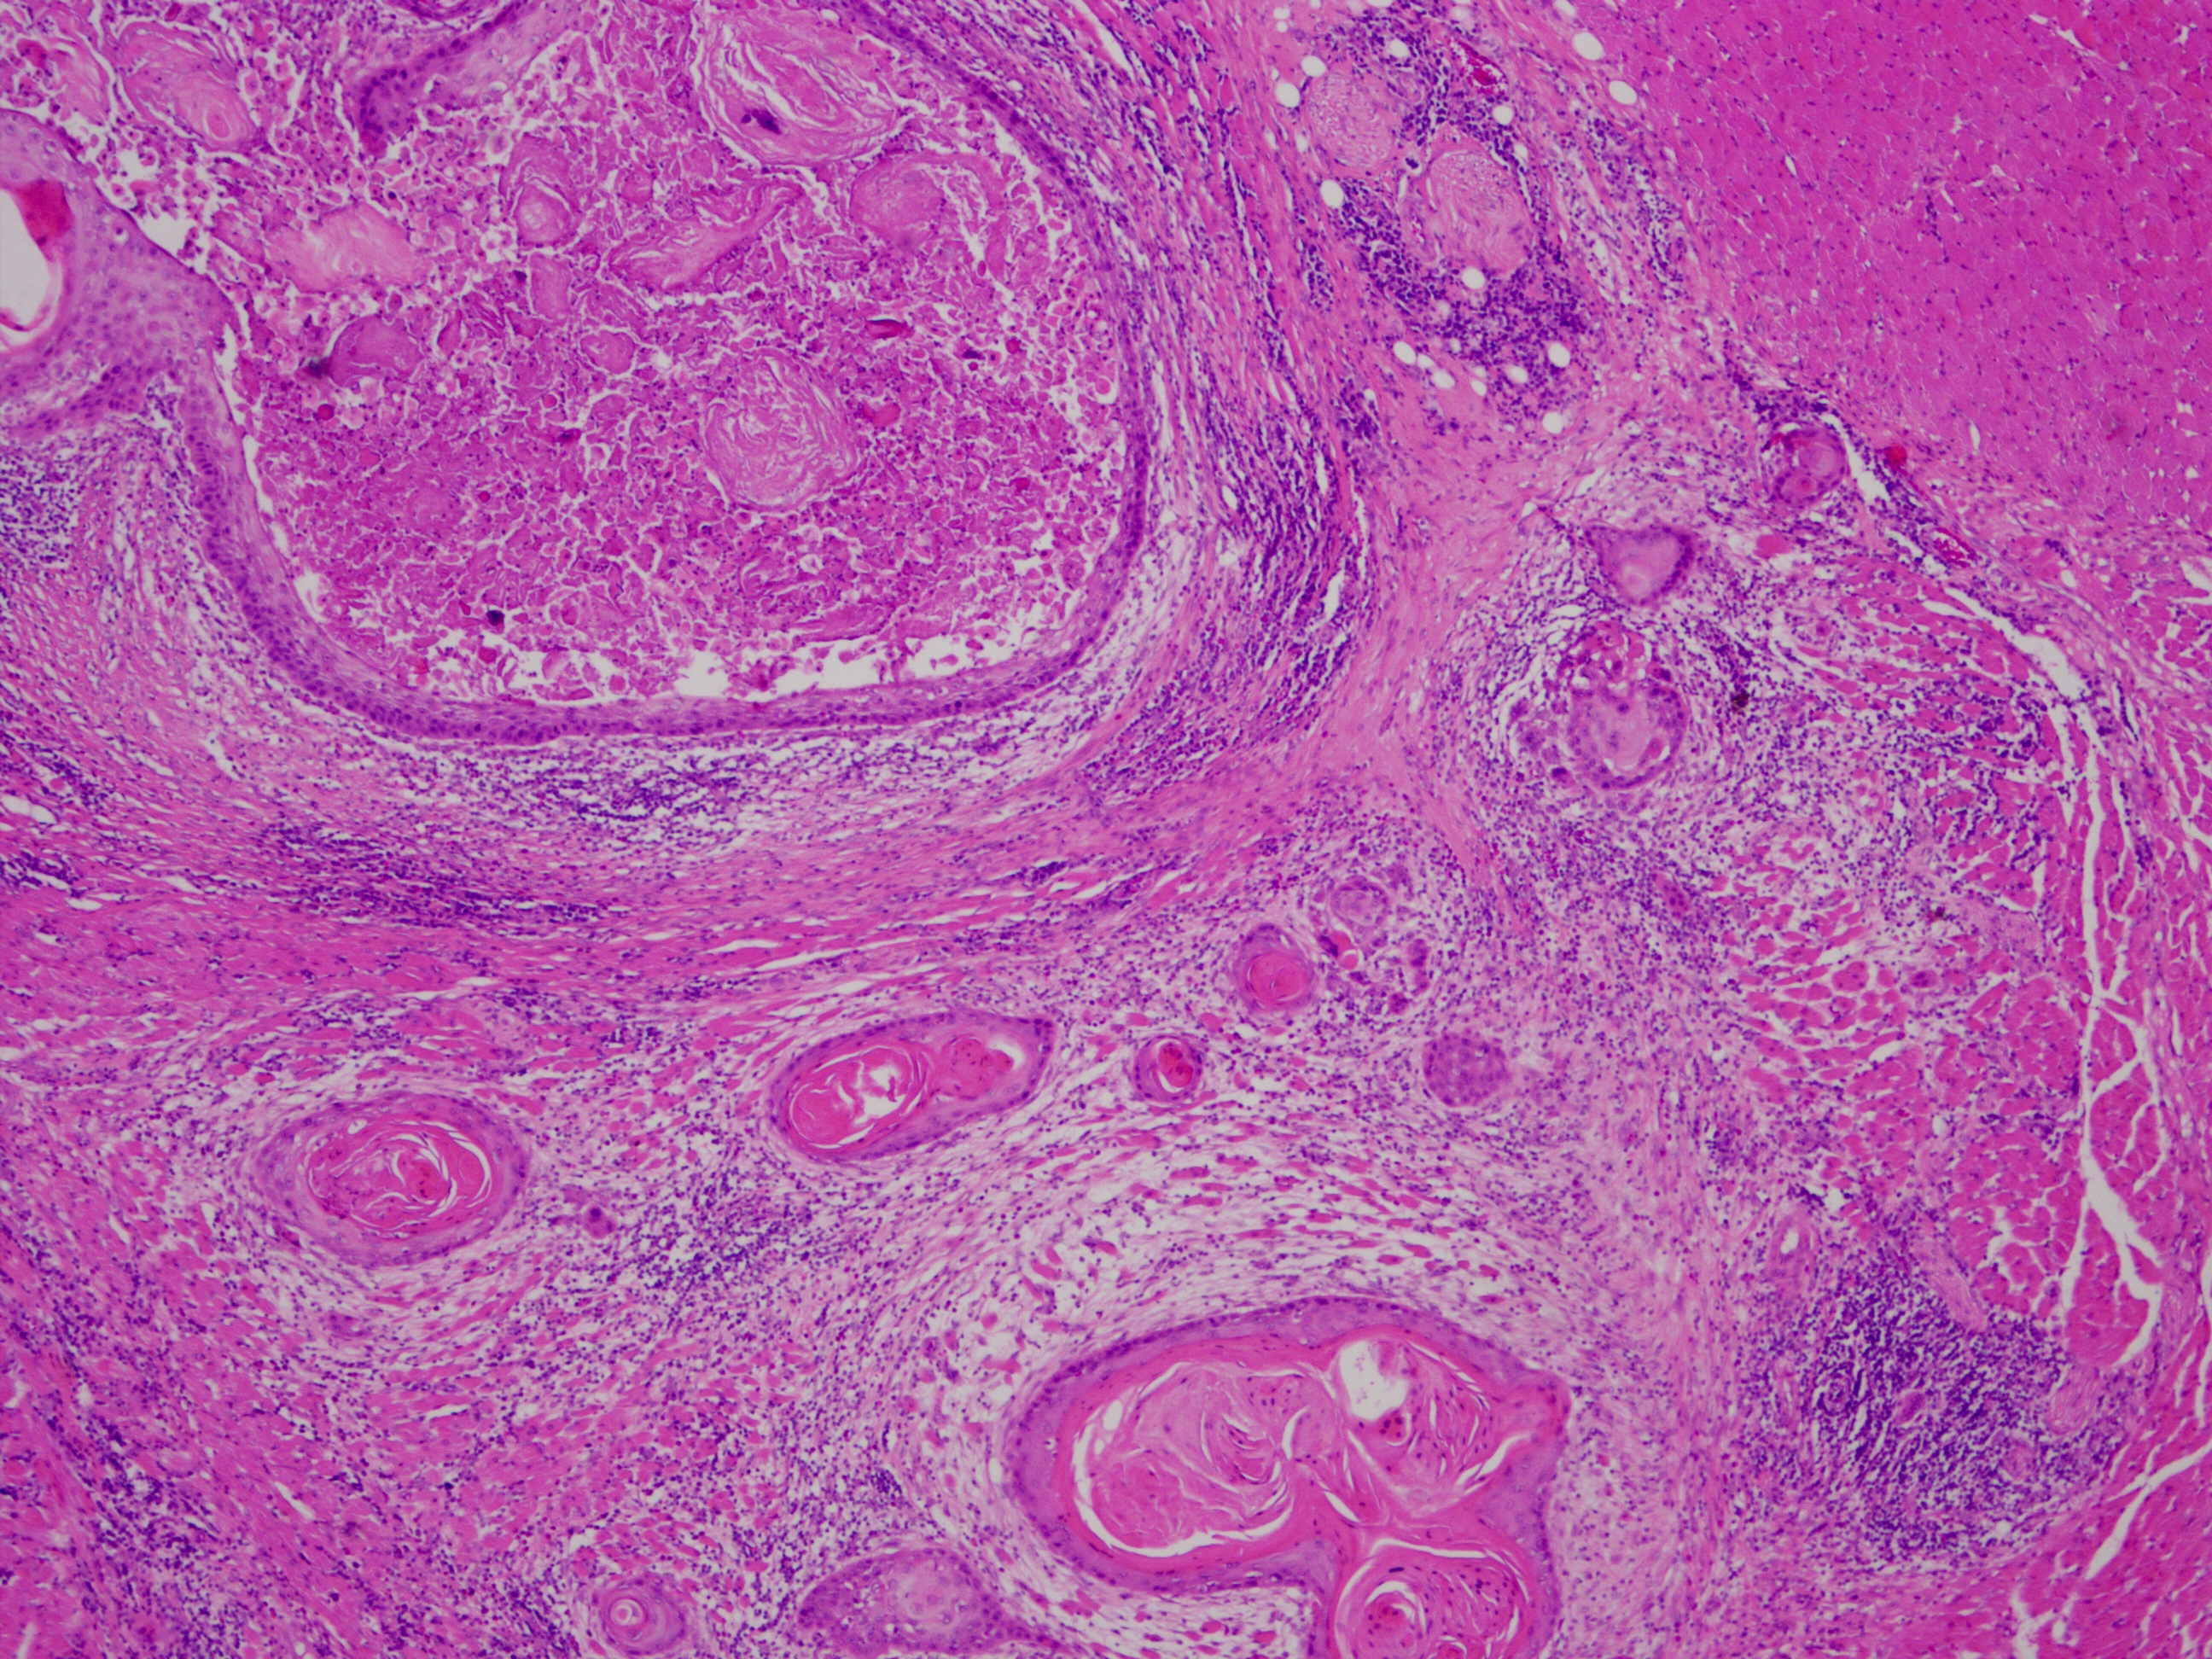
Figure 1. H&E, original magnification x40.
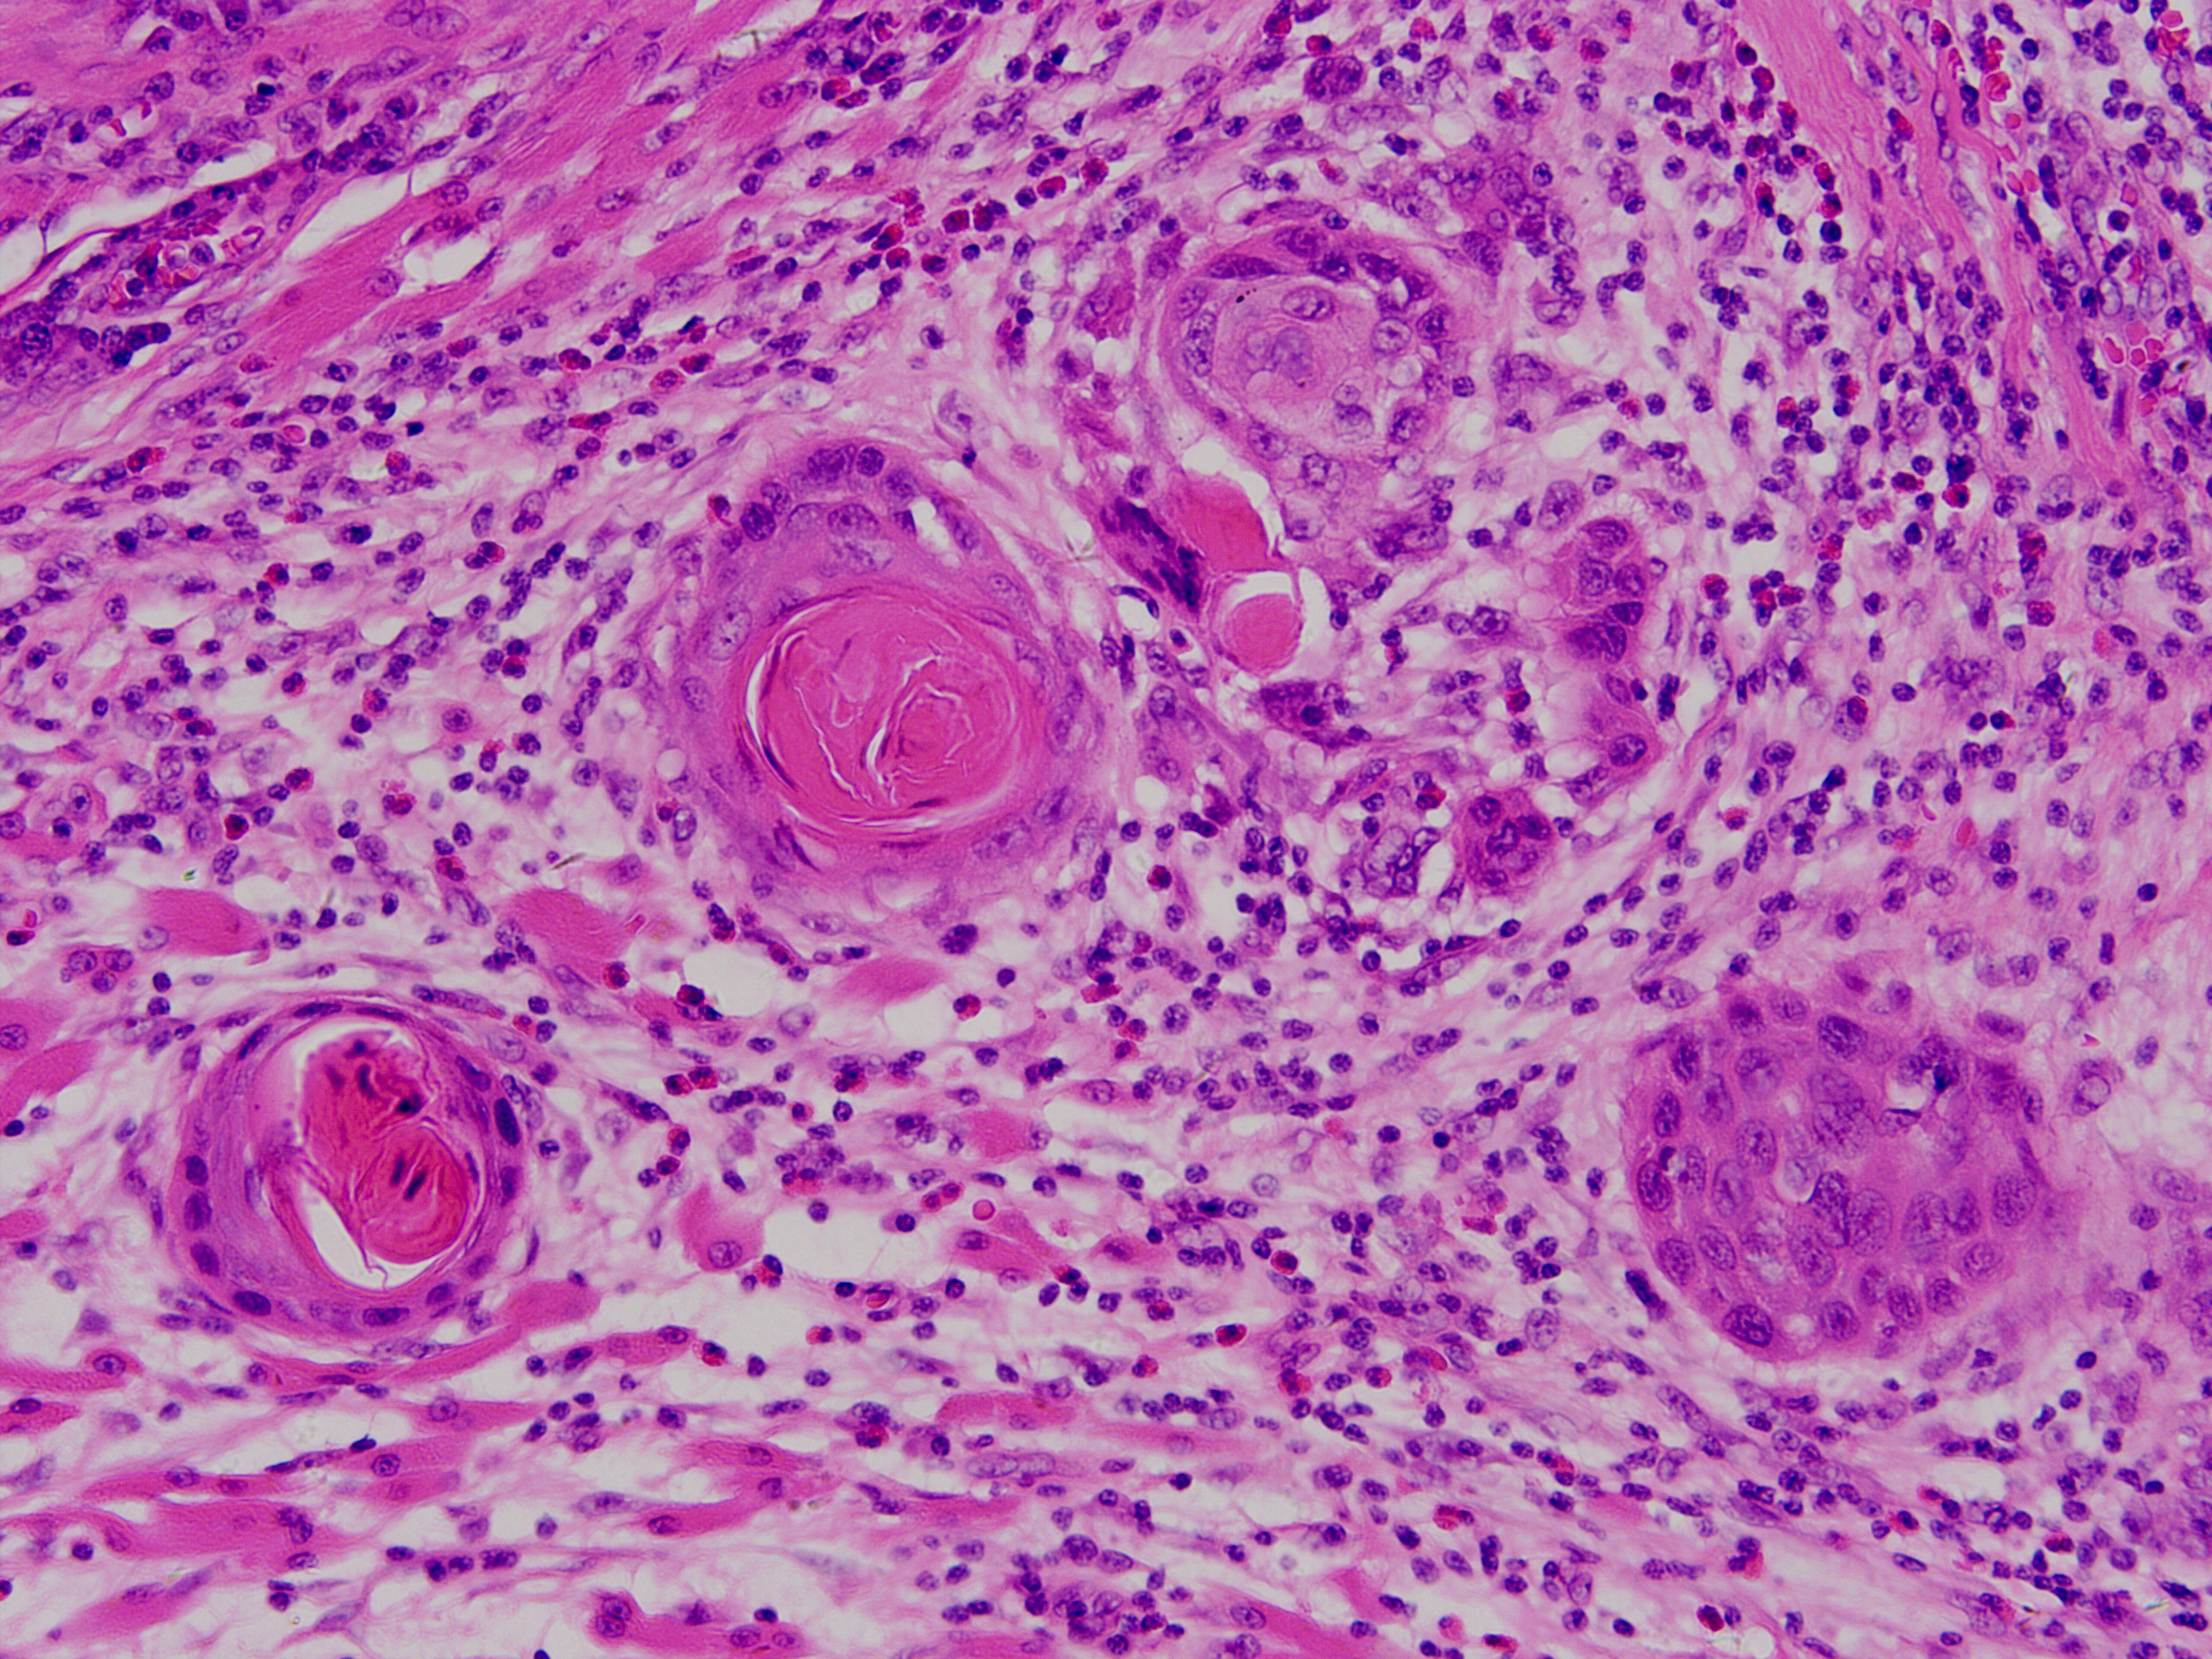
Figure 2. H&E, original magnification x200.
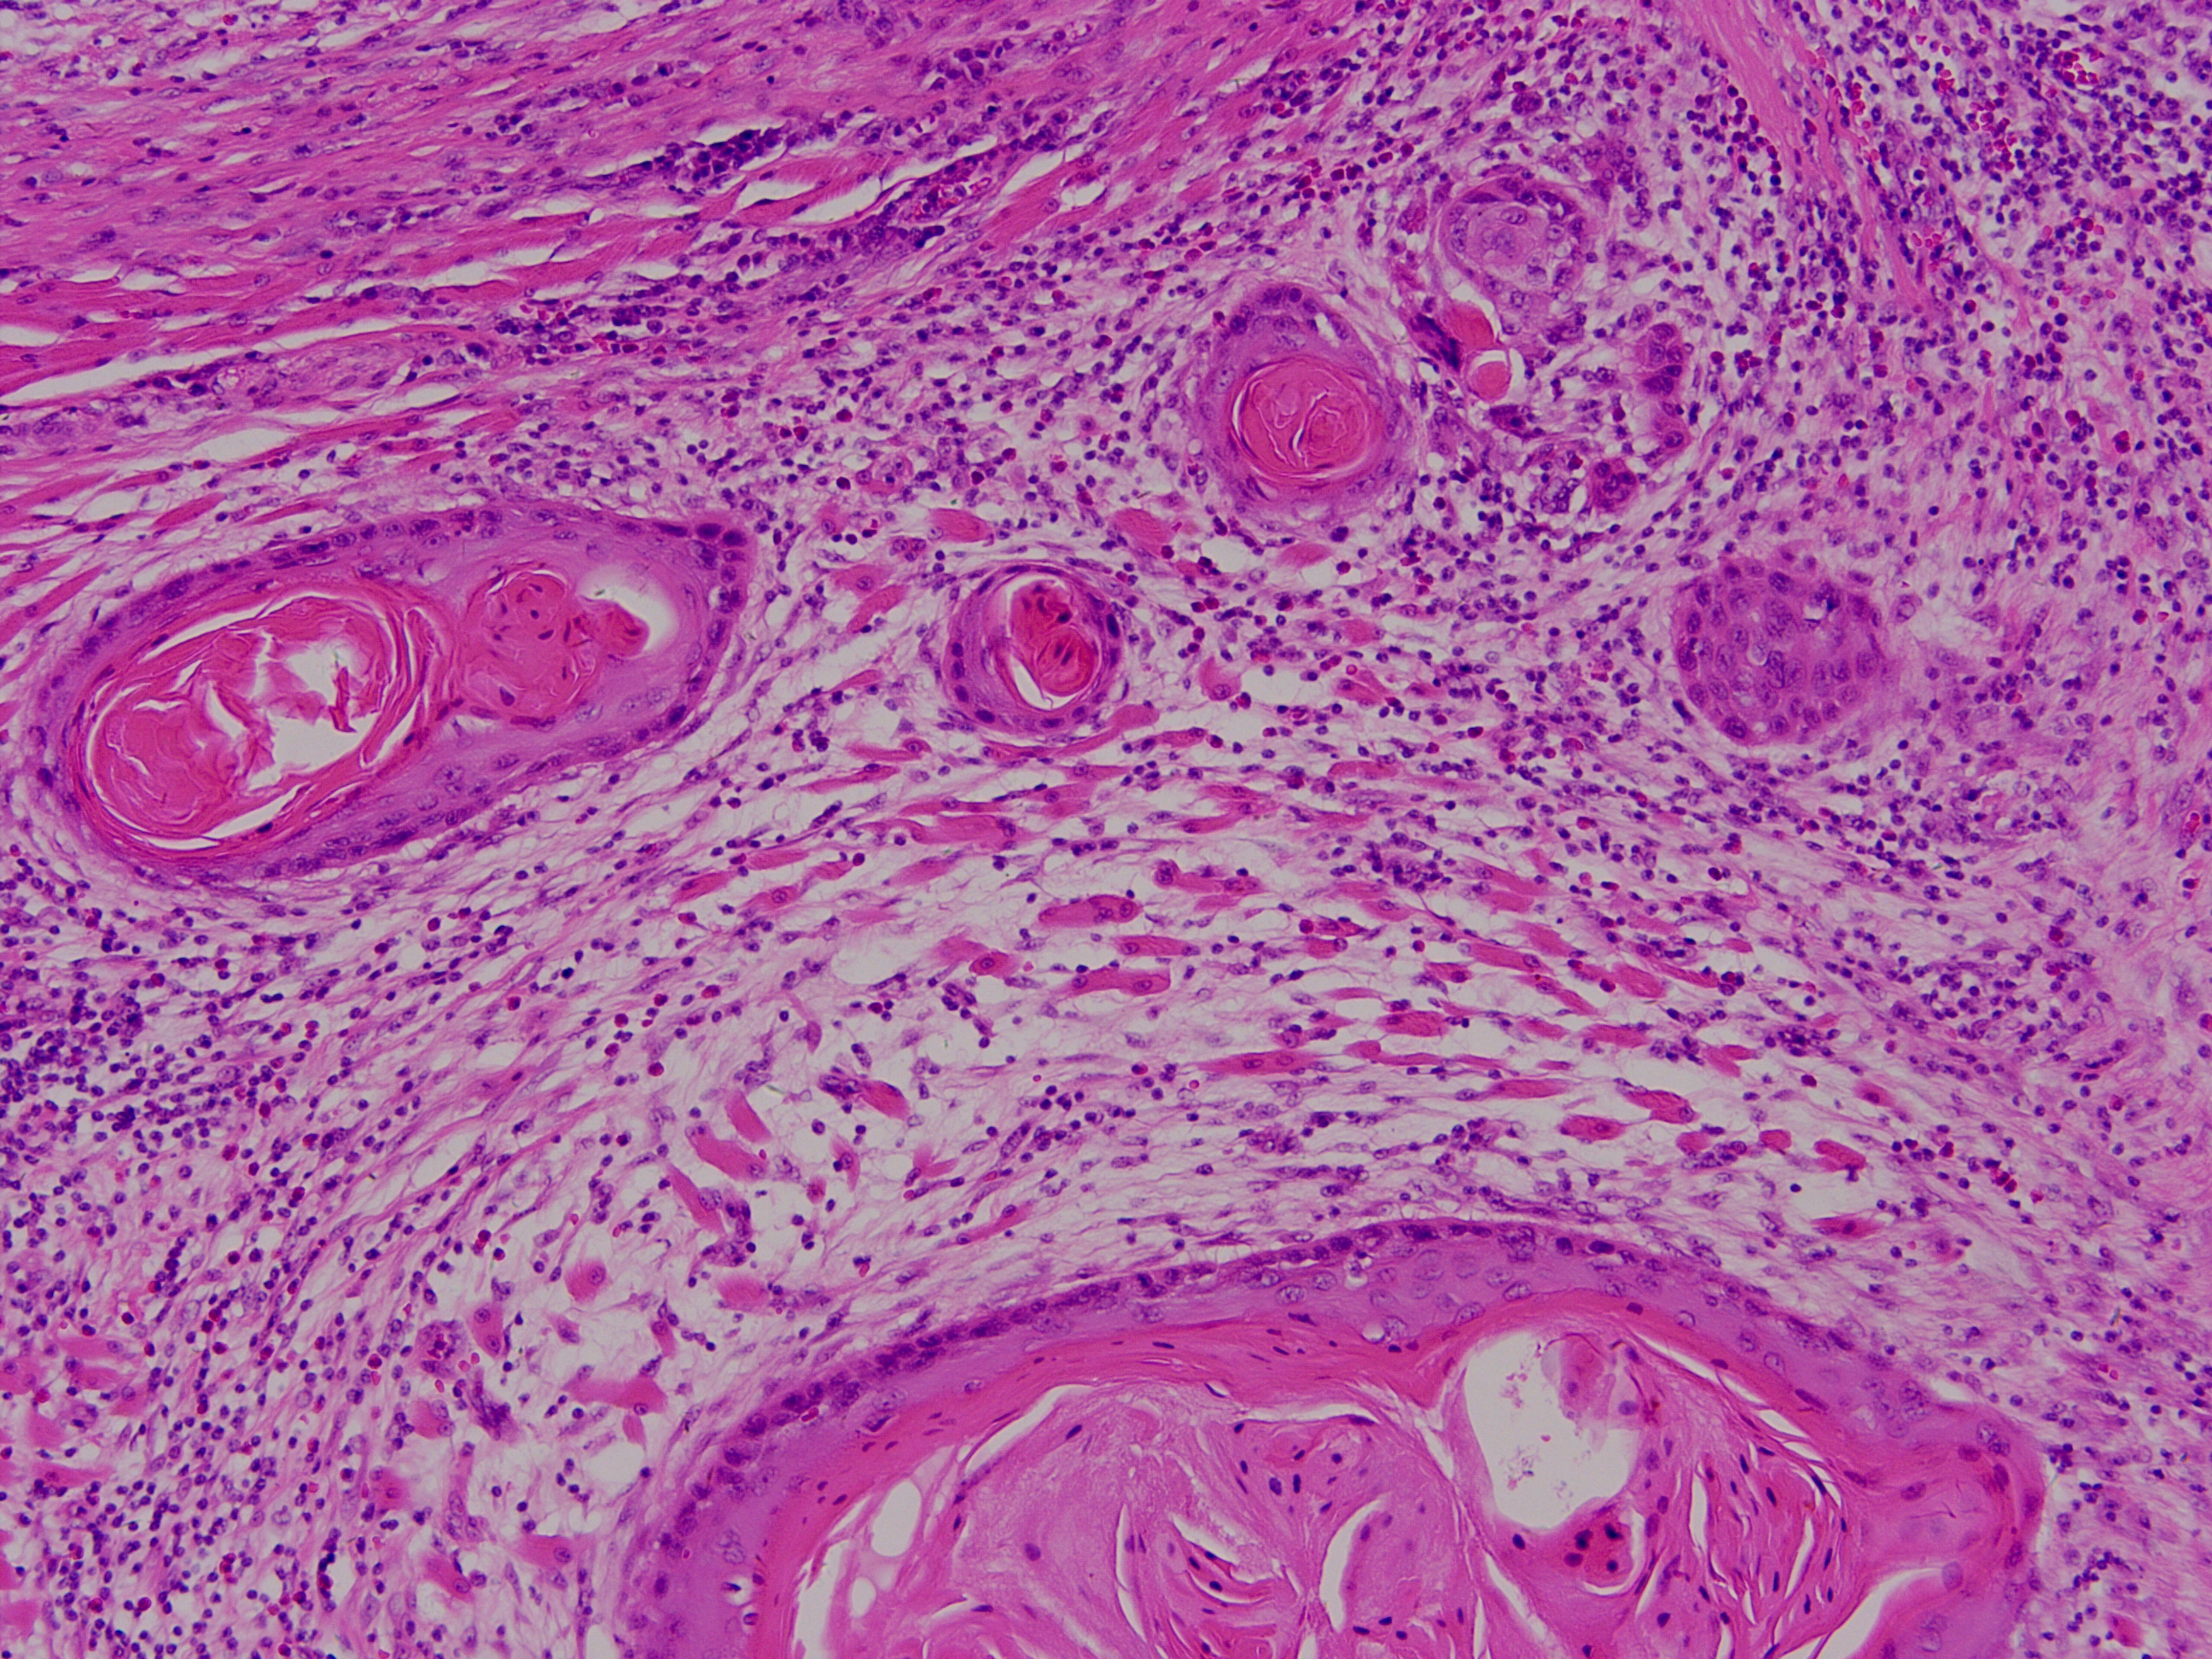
Figure 3. H&E, original magnification x100.
H&E section from the tongue showing the core of the tumor.
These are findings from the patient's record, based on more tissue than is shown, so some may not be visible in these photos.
The patient's tumor was reported as moderately differentiated squamous cell carcinoma (G2). The record notes lymph node metastasis. There is no record of perineural invasion or vascular invasion. The surgical margin was negative.